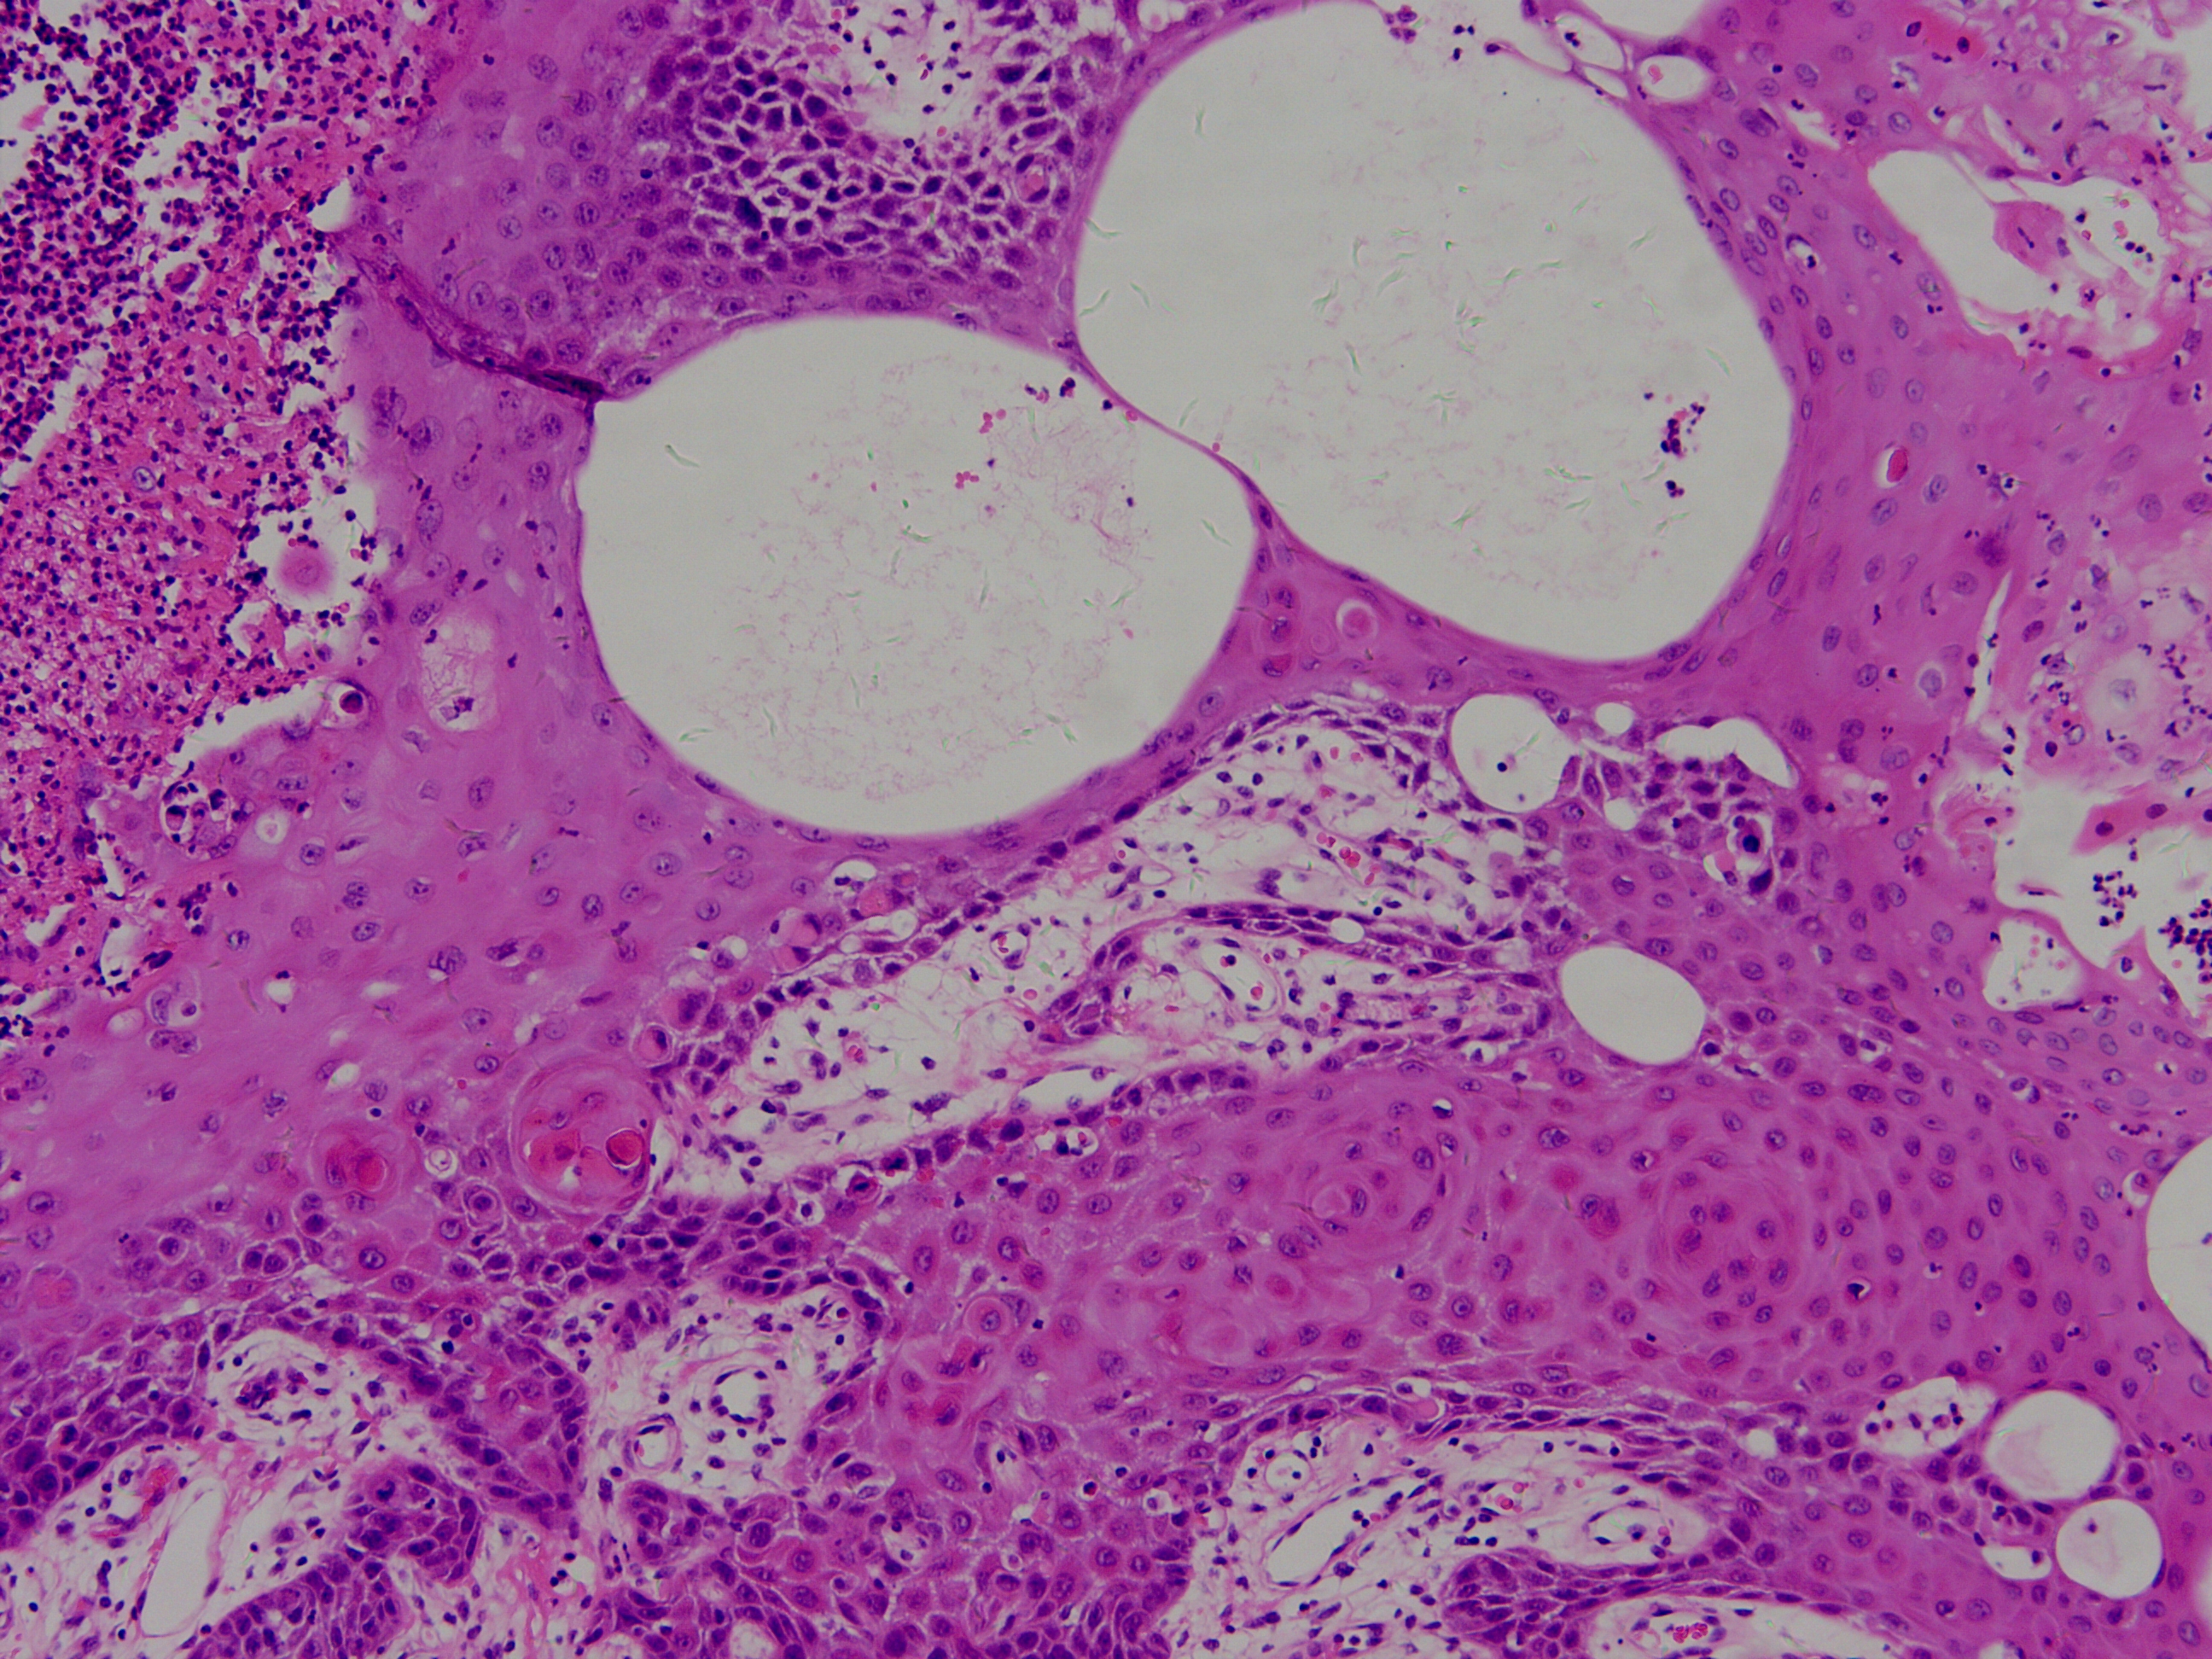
Above: original magnification x100.
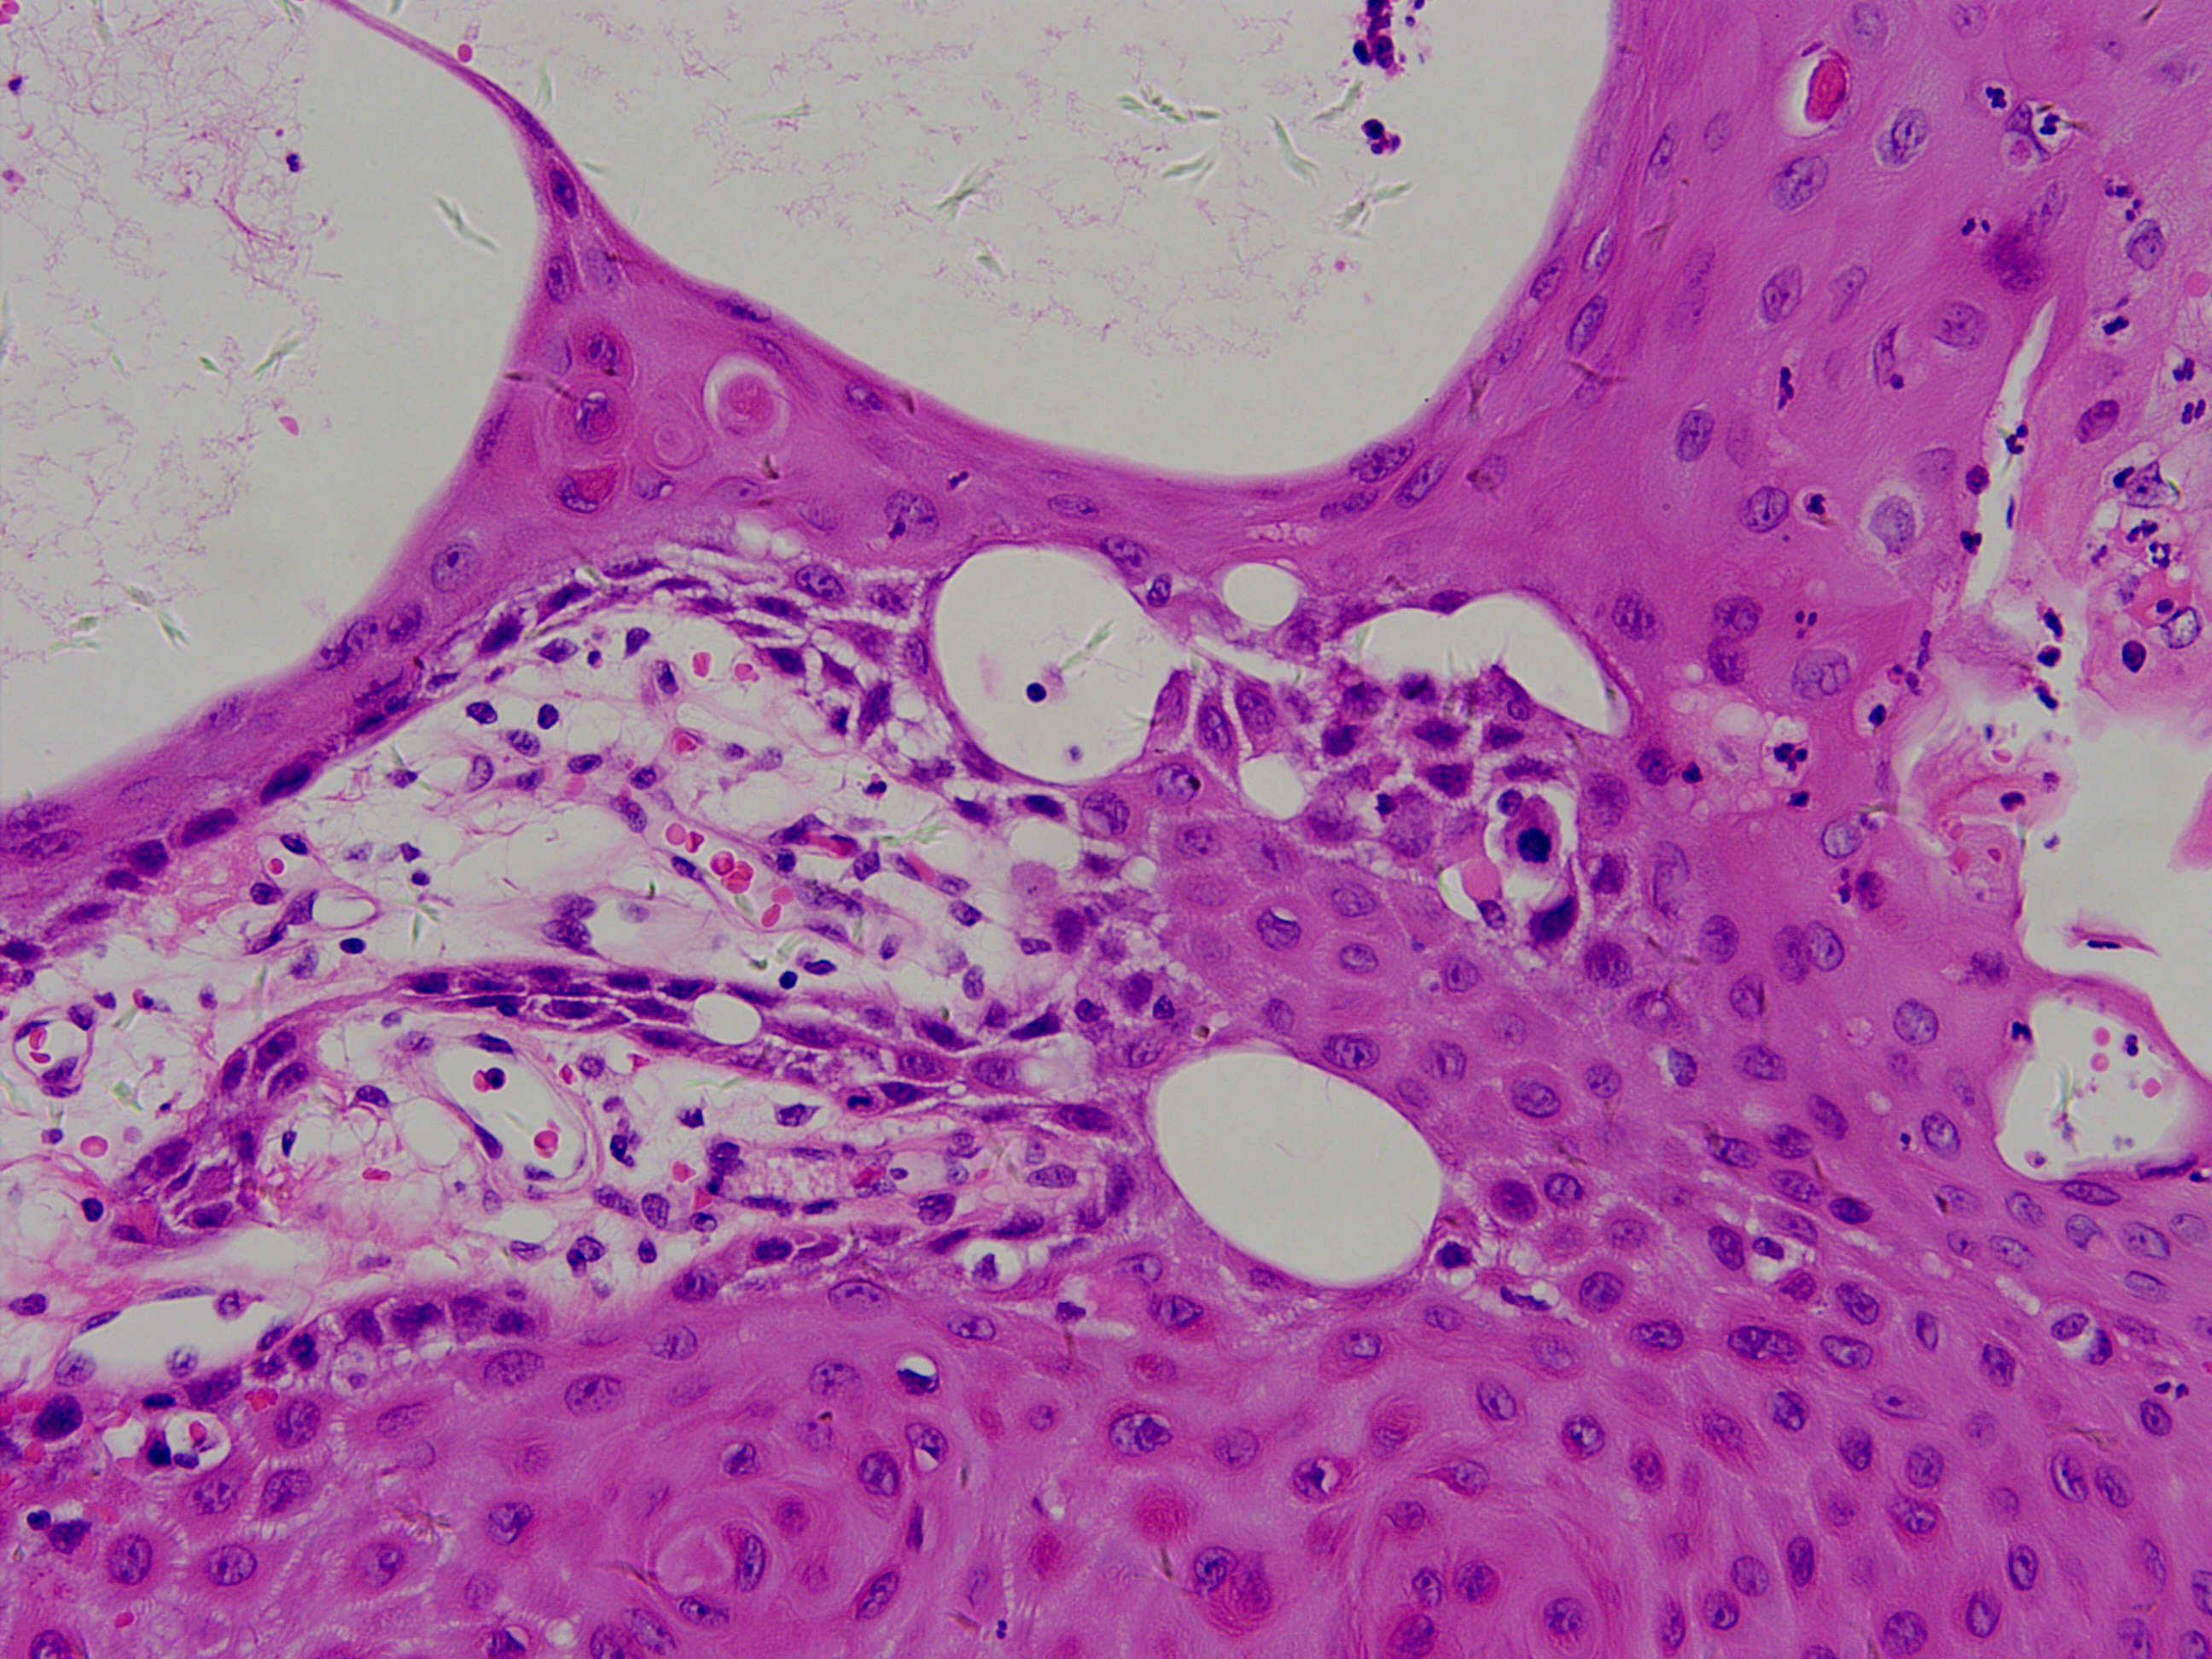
Above: original magnification x200.
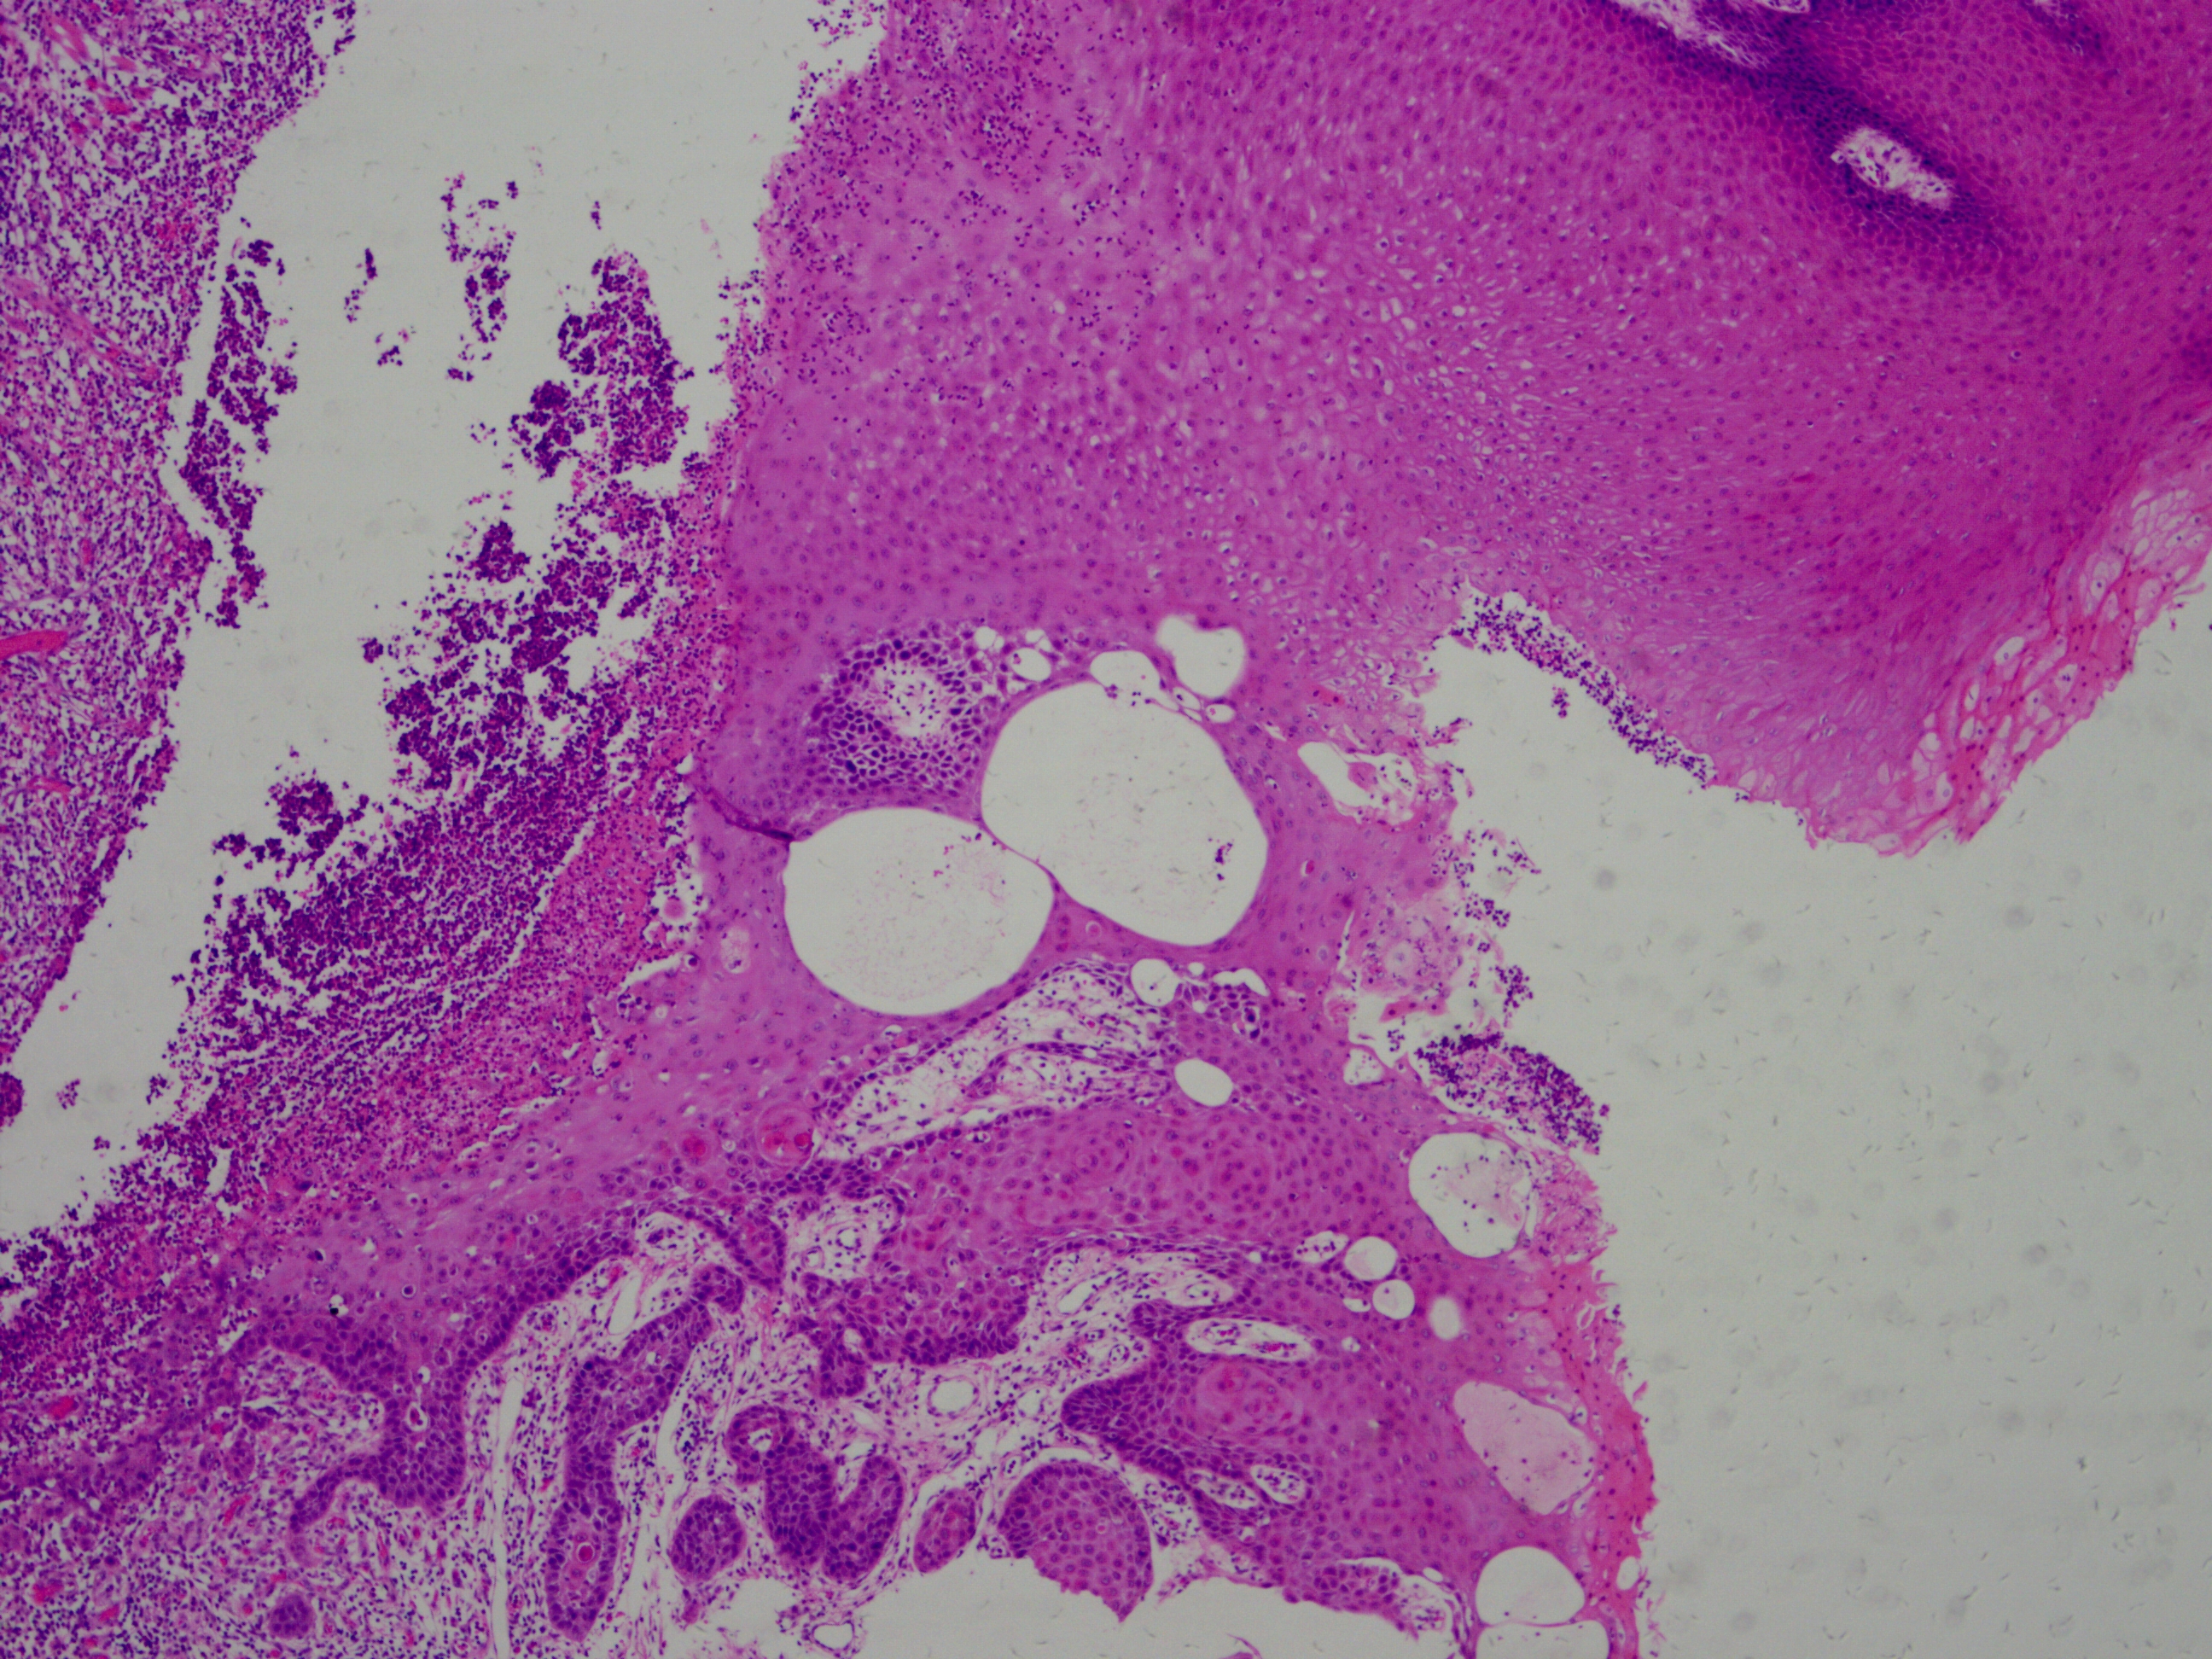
Above: original magnification x40.
Three views of one area: a lesion removed from the tongue, stained with H&E, showing the lesion.
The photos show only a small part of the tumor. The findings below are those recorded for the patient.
{"diagnosis": "oral squamous cell carcinoma", "differentiation": "moderately differentiated", "recorded_in_chart": {"vascular_invasion": false, "perineural_invasion": false, "lymph_node_metastasis": false, "resection_margin": "clear of tumor"}}